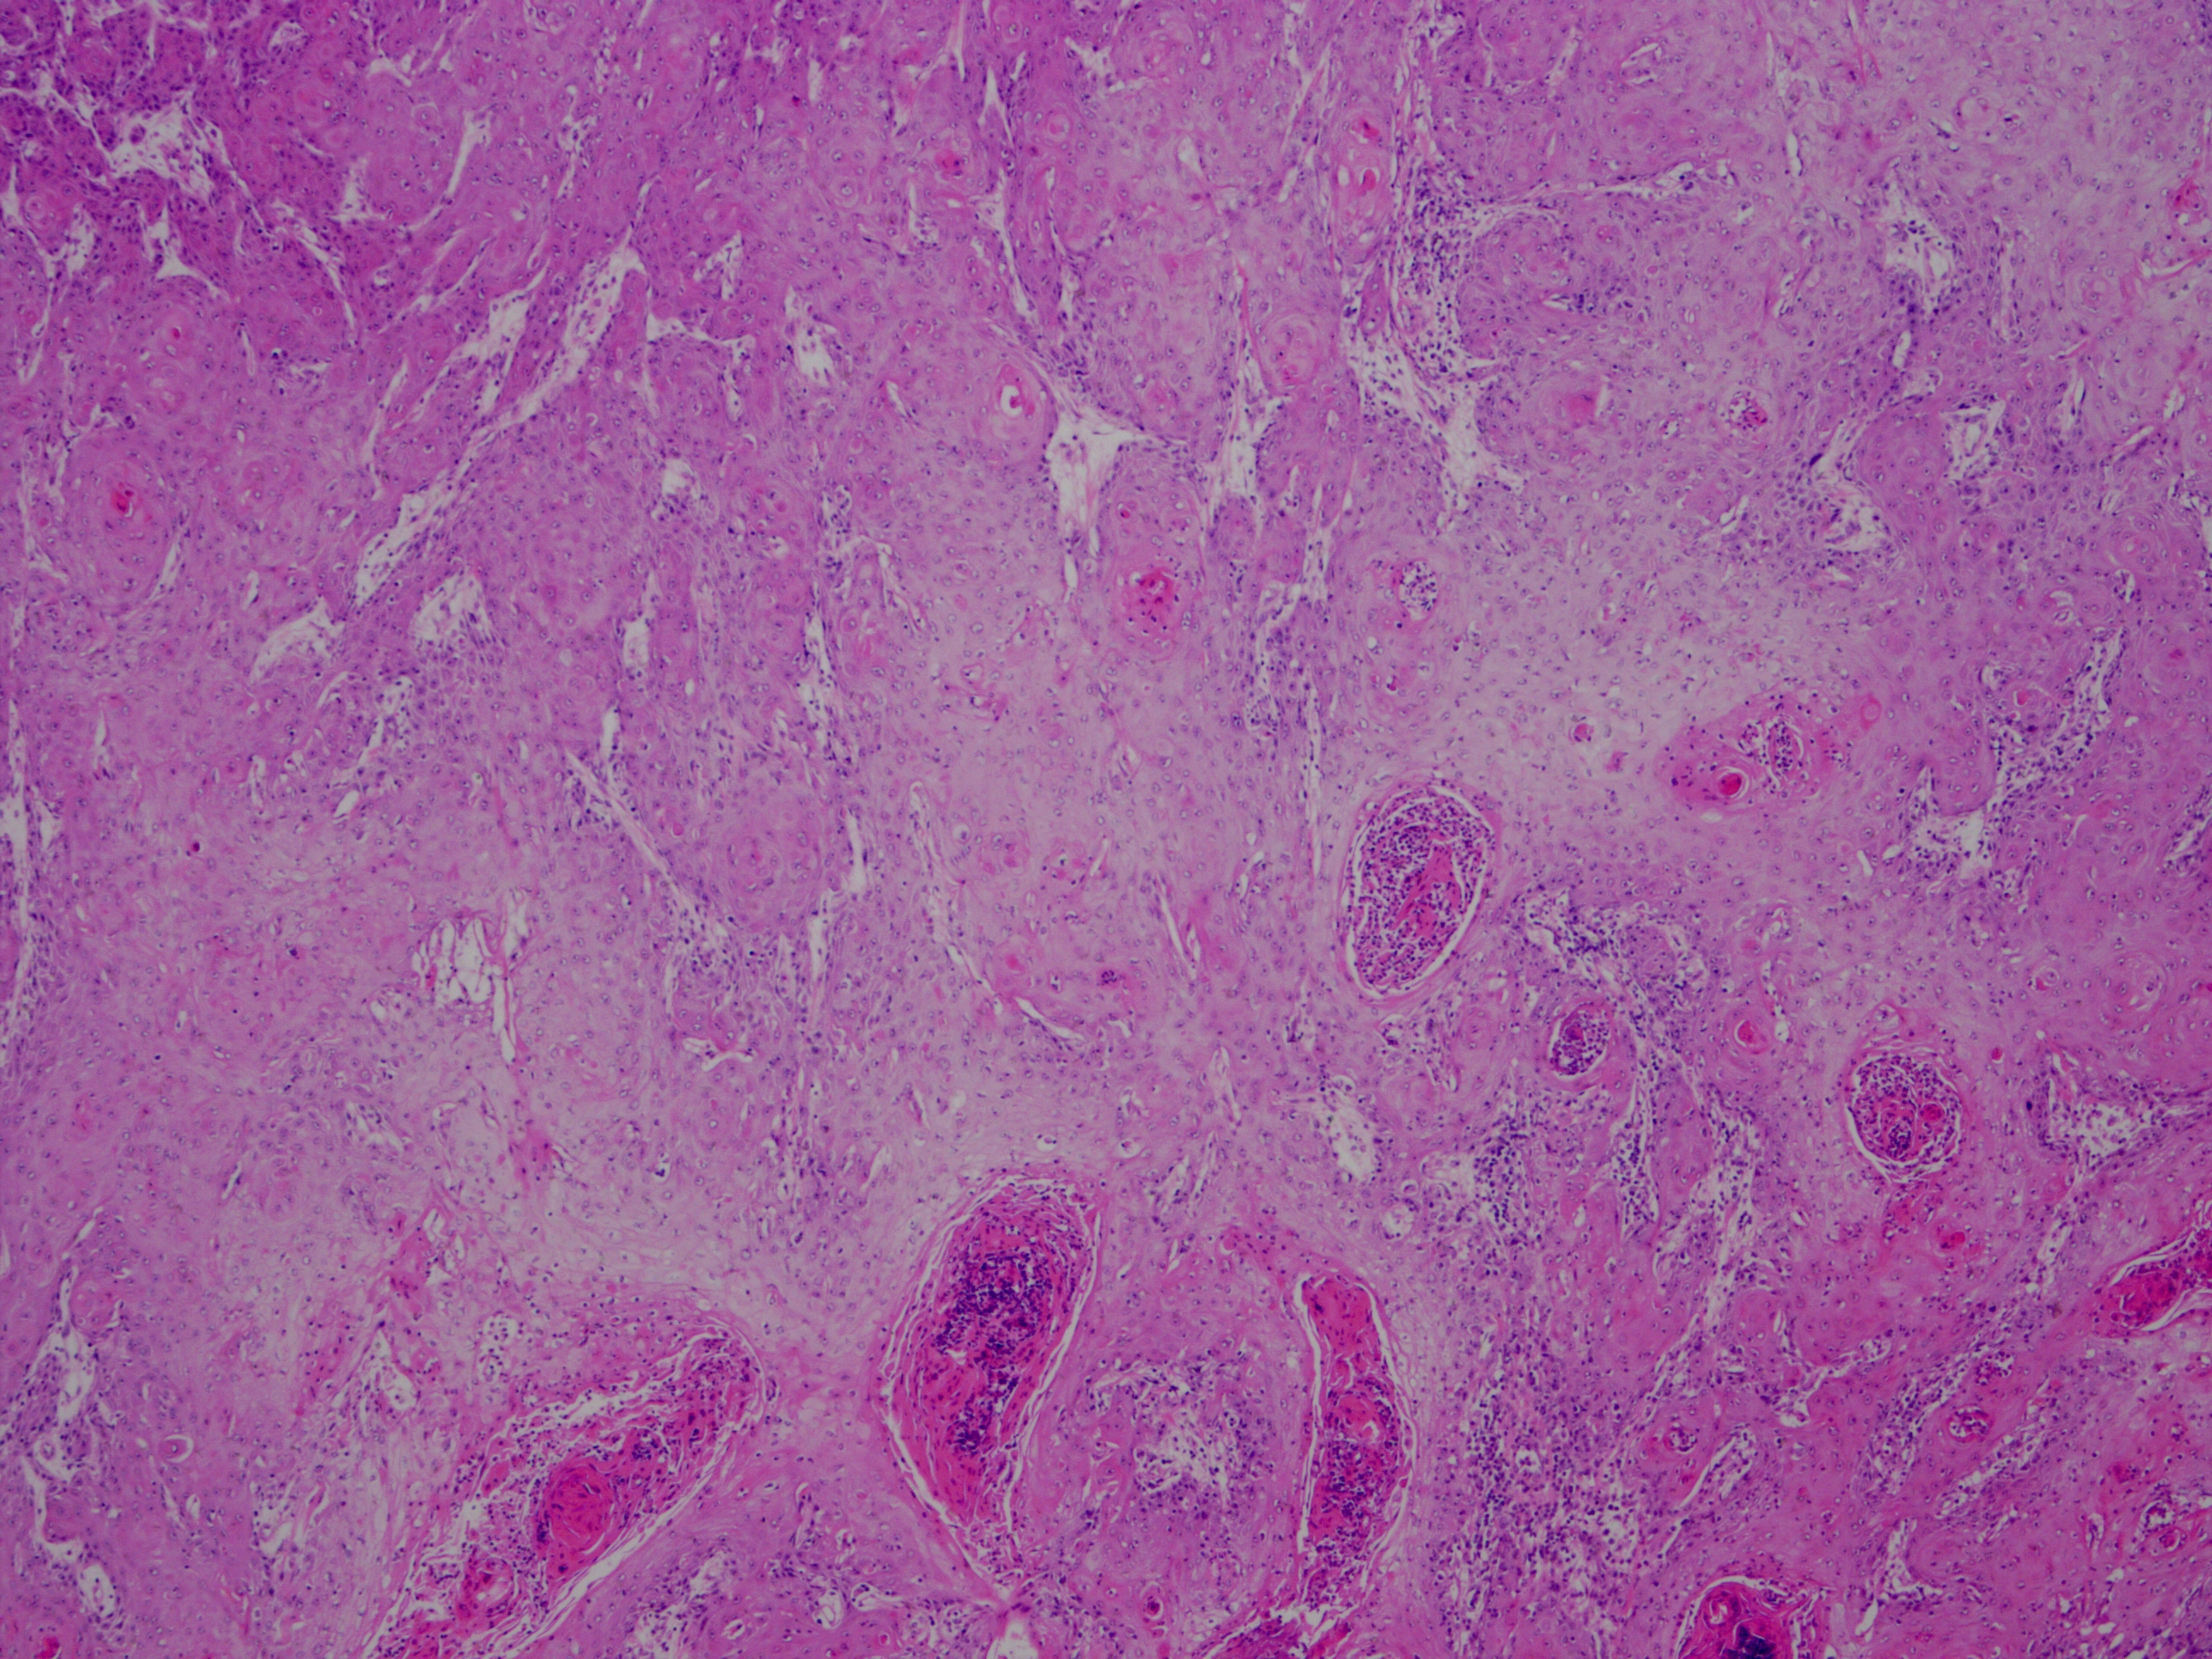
(H&E, 4× objective)
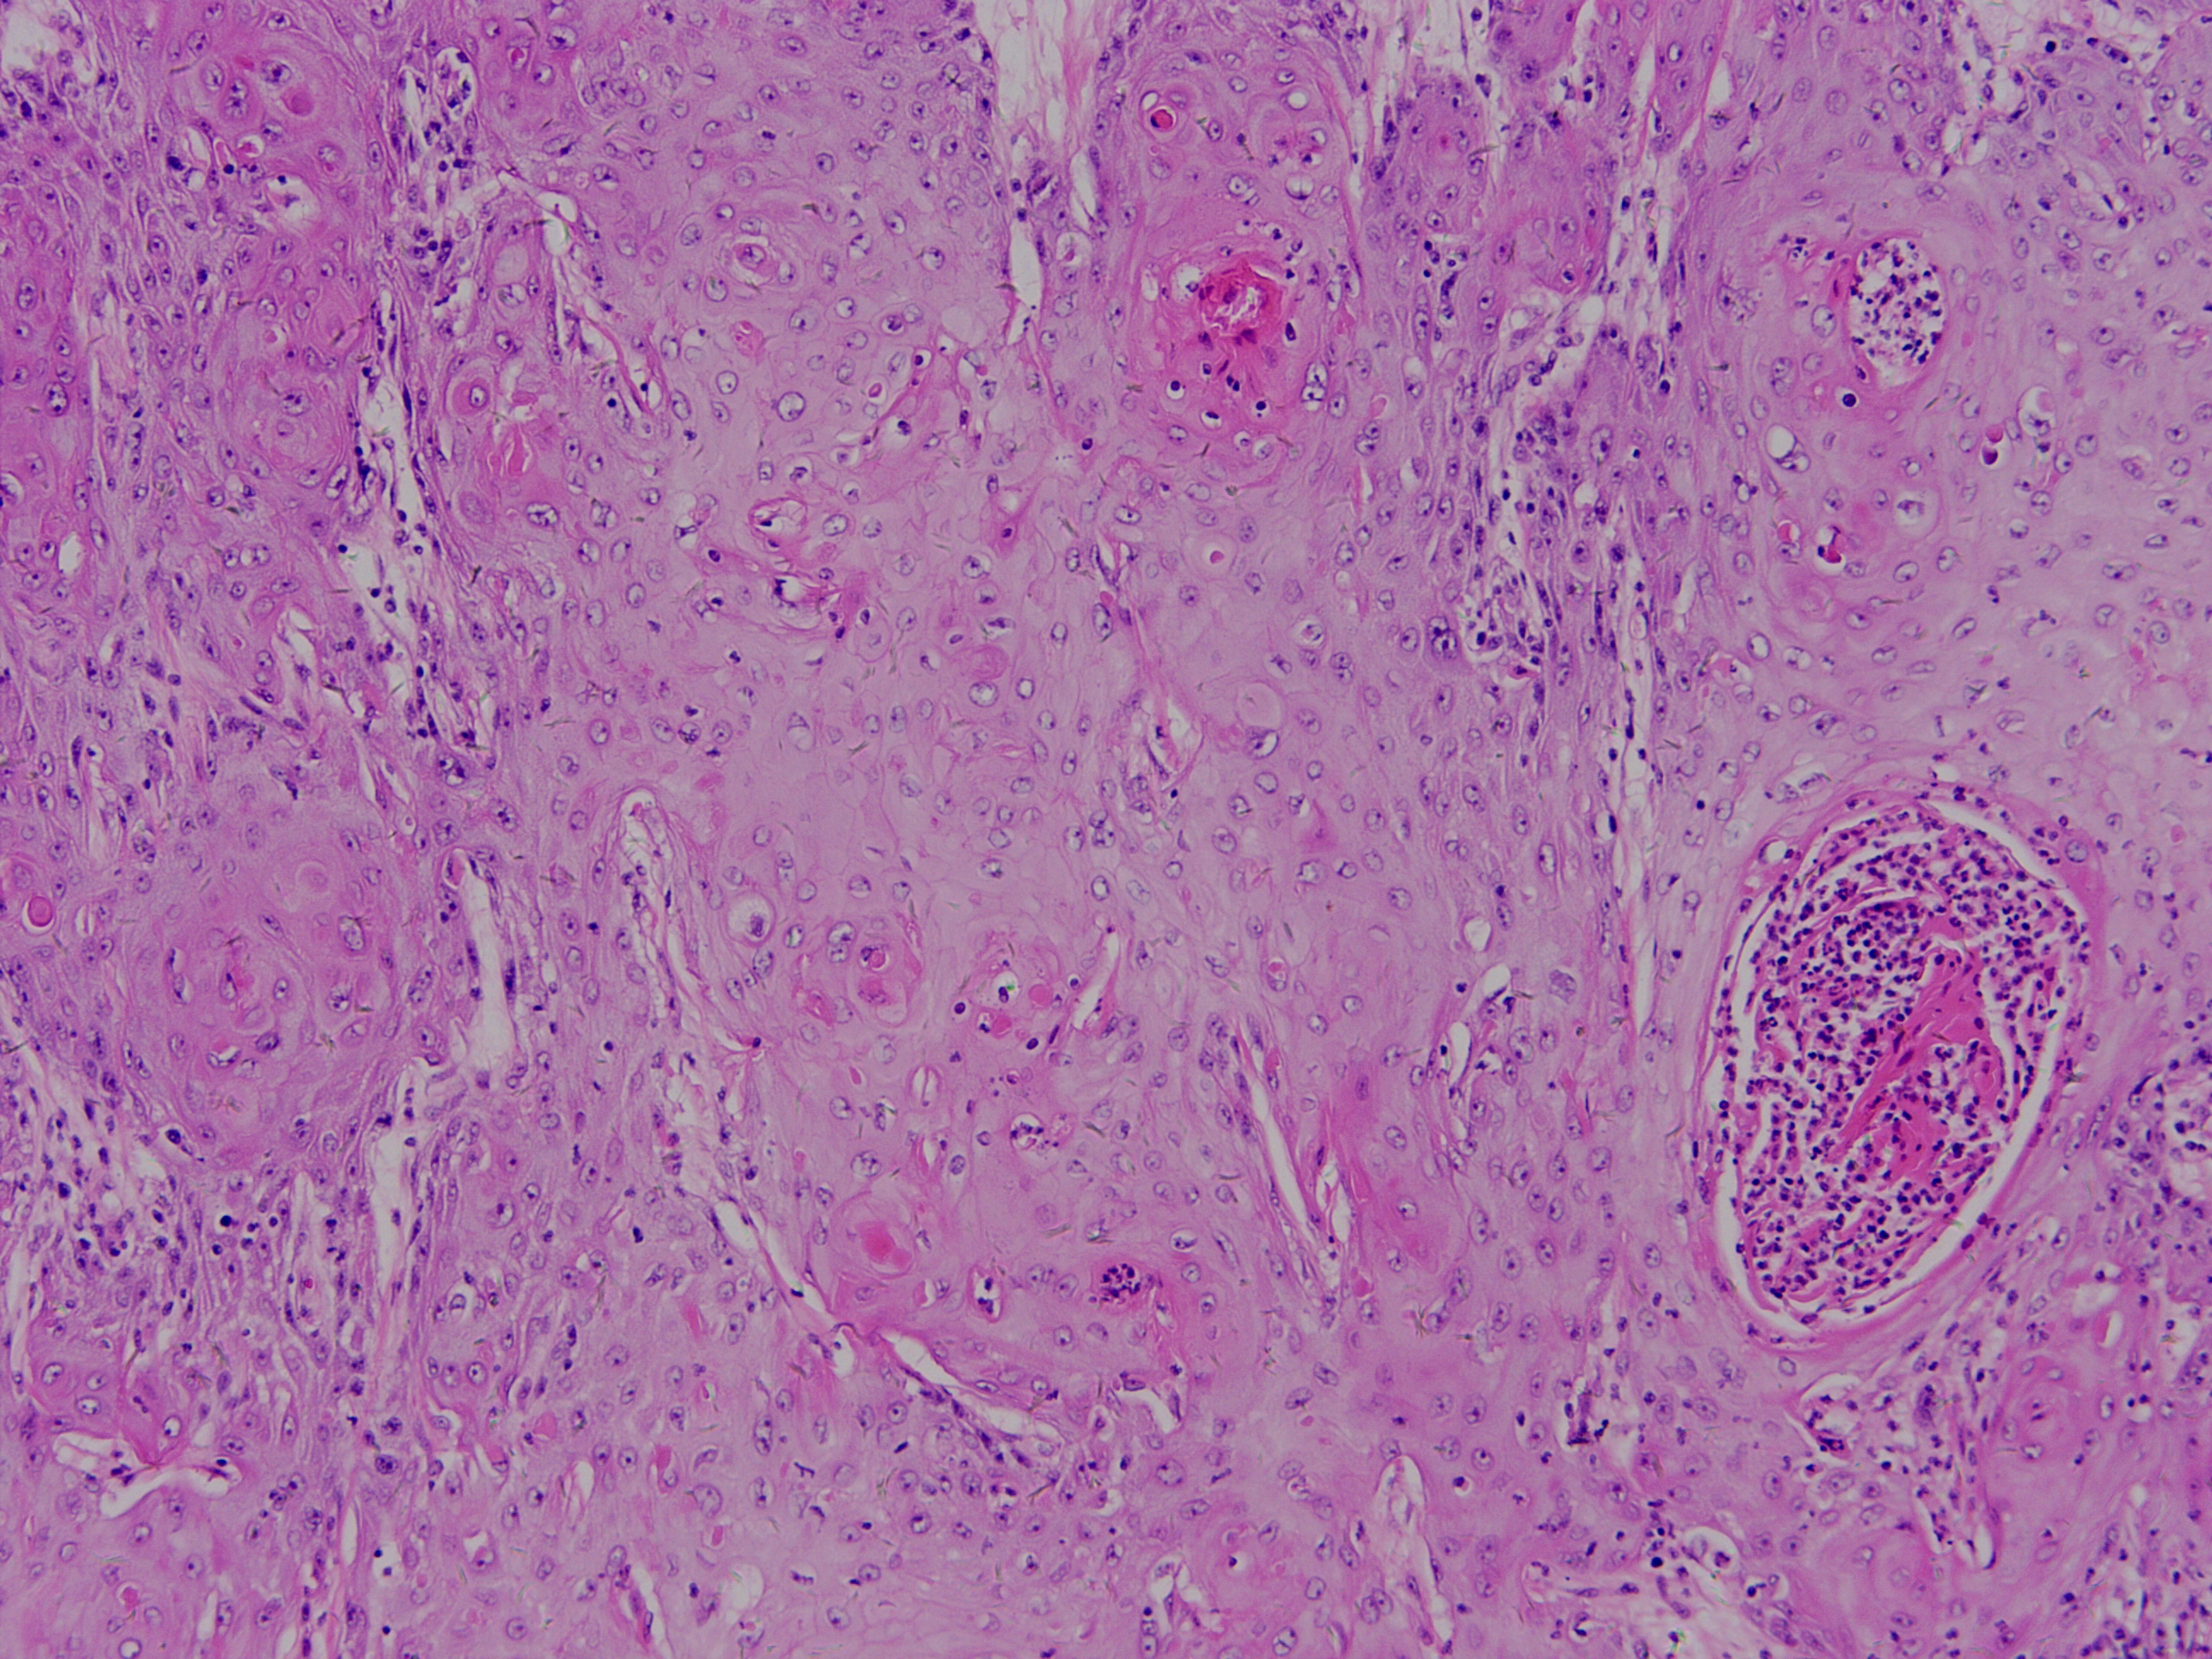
(H&E, 10× objective)
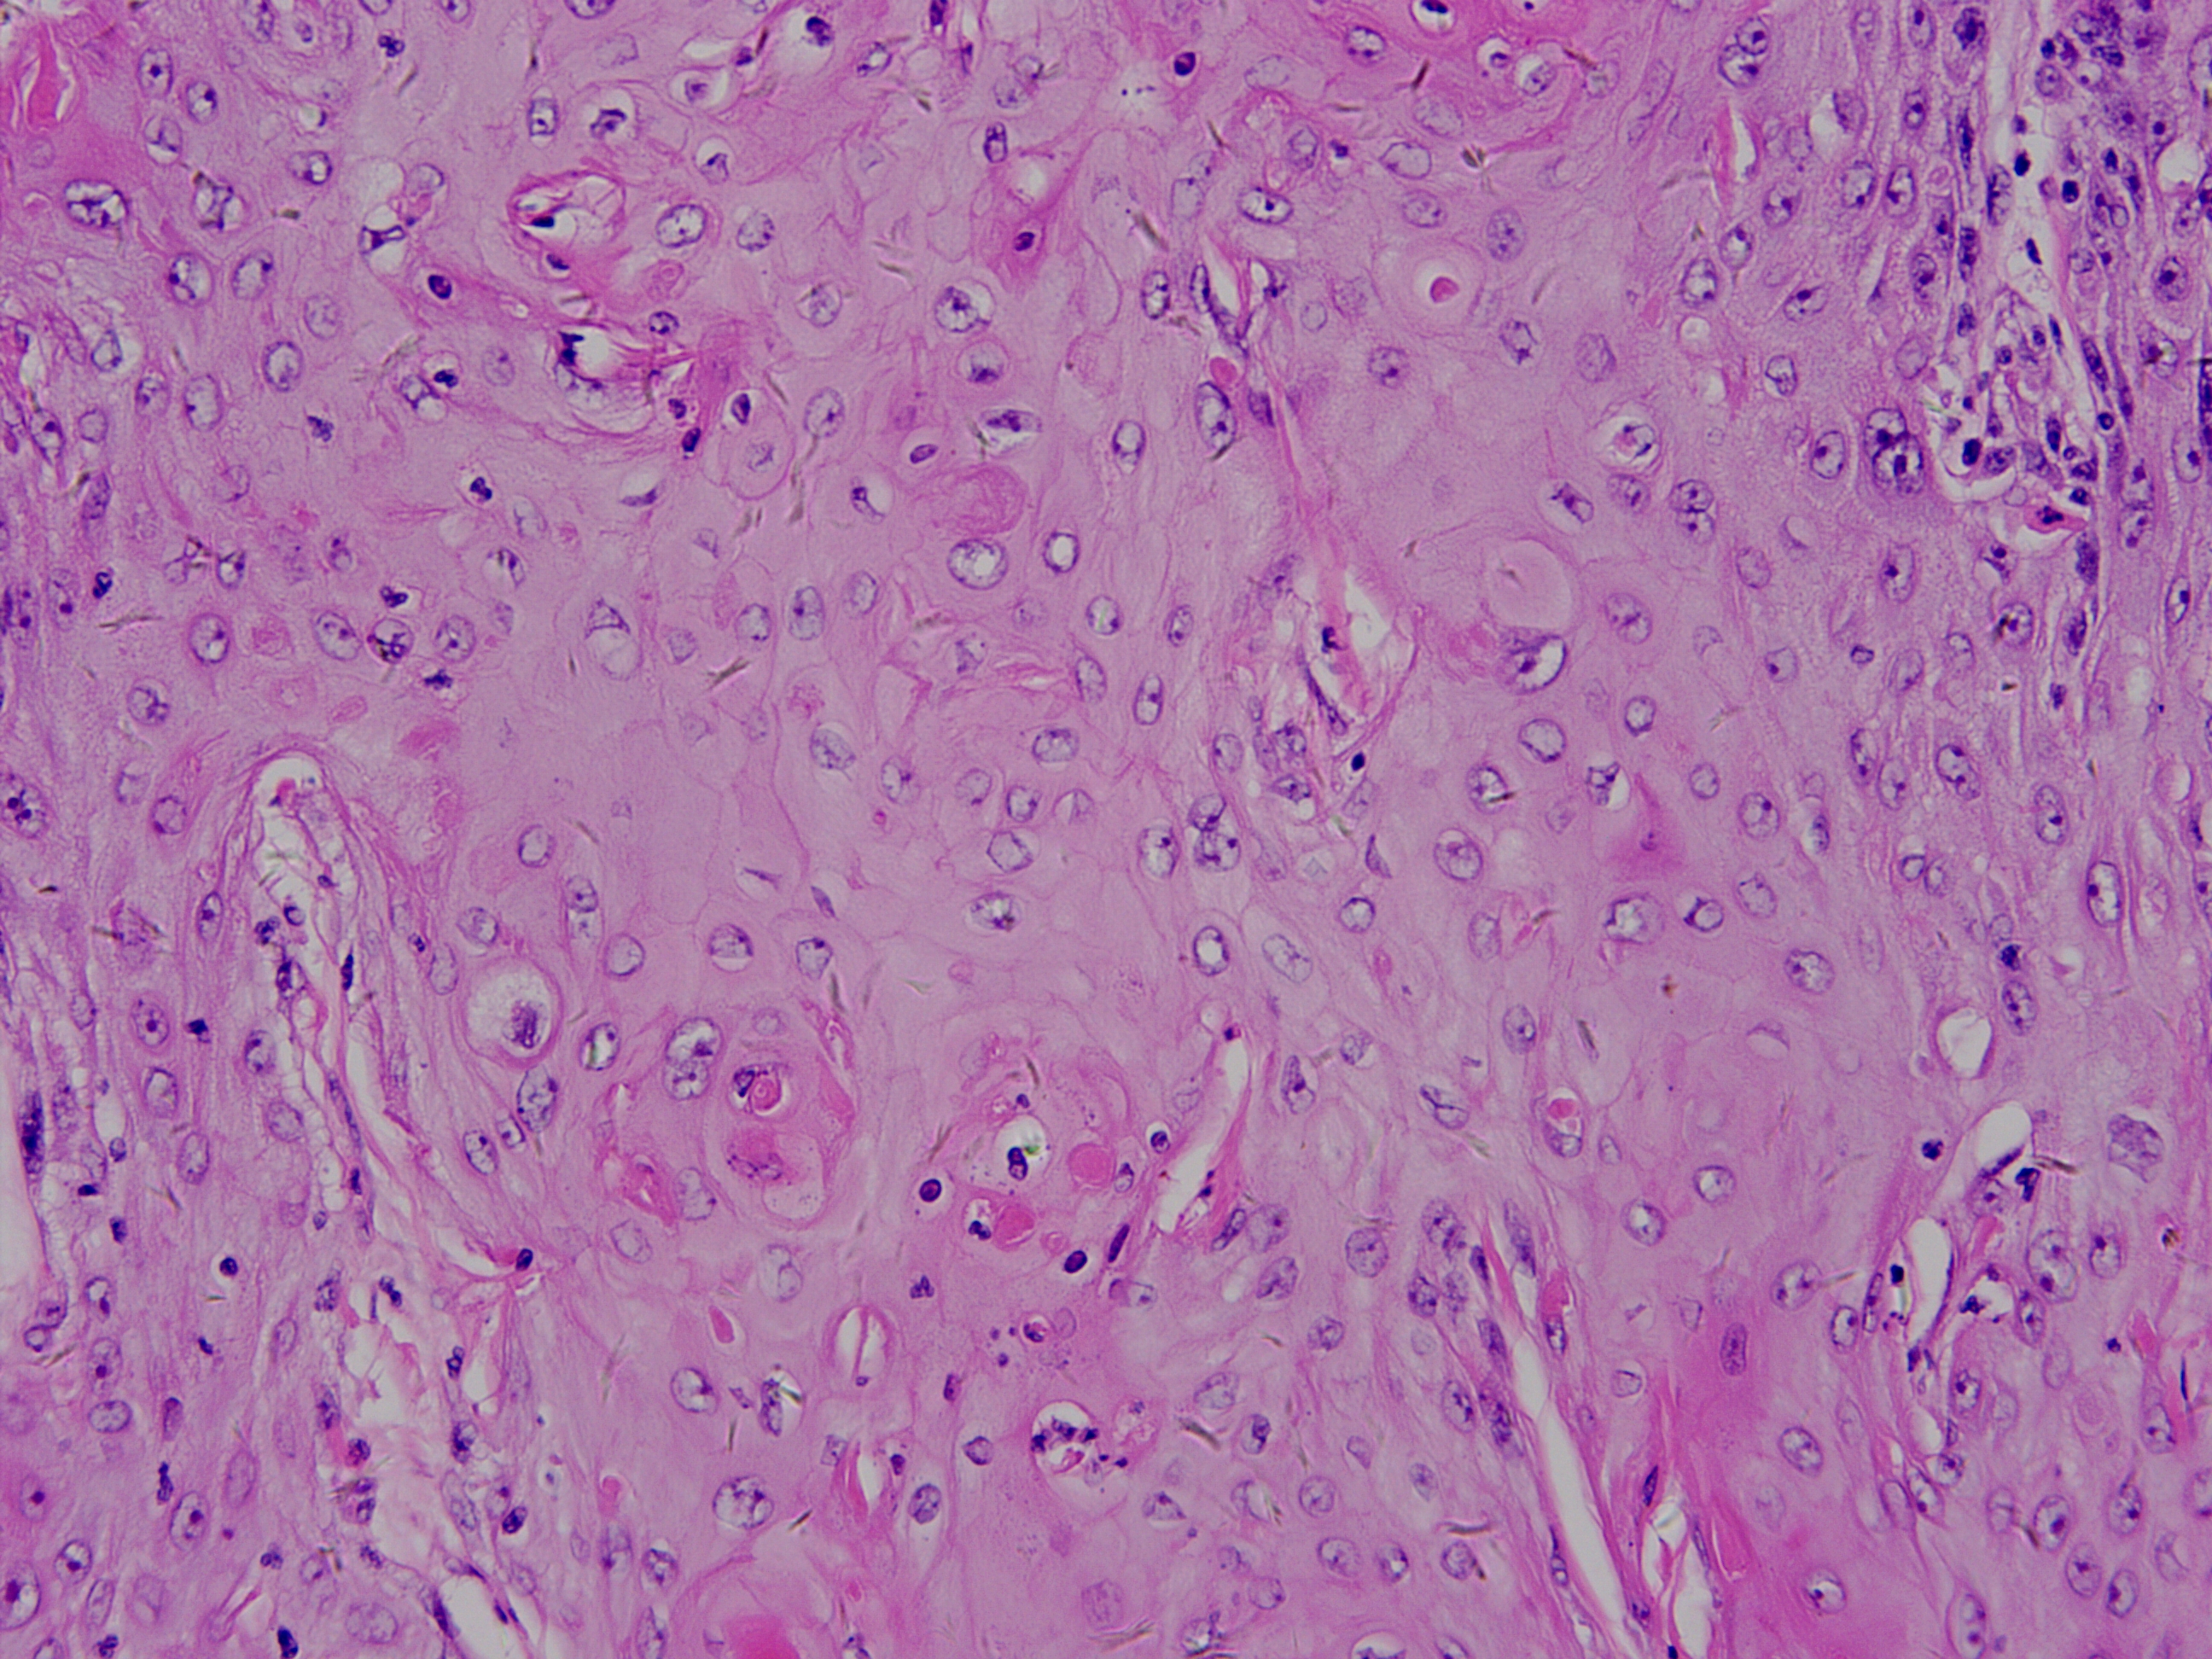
(H&E, 20× objective)
H&E-stained tissue from a patient who had surgery for a lesion of the gingiva or jaw. The photos show the core of the tumor.
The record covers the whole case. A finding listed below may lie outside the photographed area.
{
  "diagnosis": "squamous cell carcinoma",
  "differentiation": "moderately differentiated",
  "recorded_in_chart": {
    "vascular_invasion": false,
    "perineural_invasion": false,
    "lymph_node_metastasis": false
  }
}